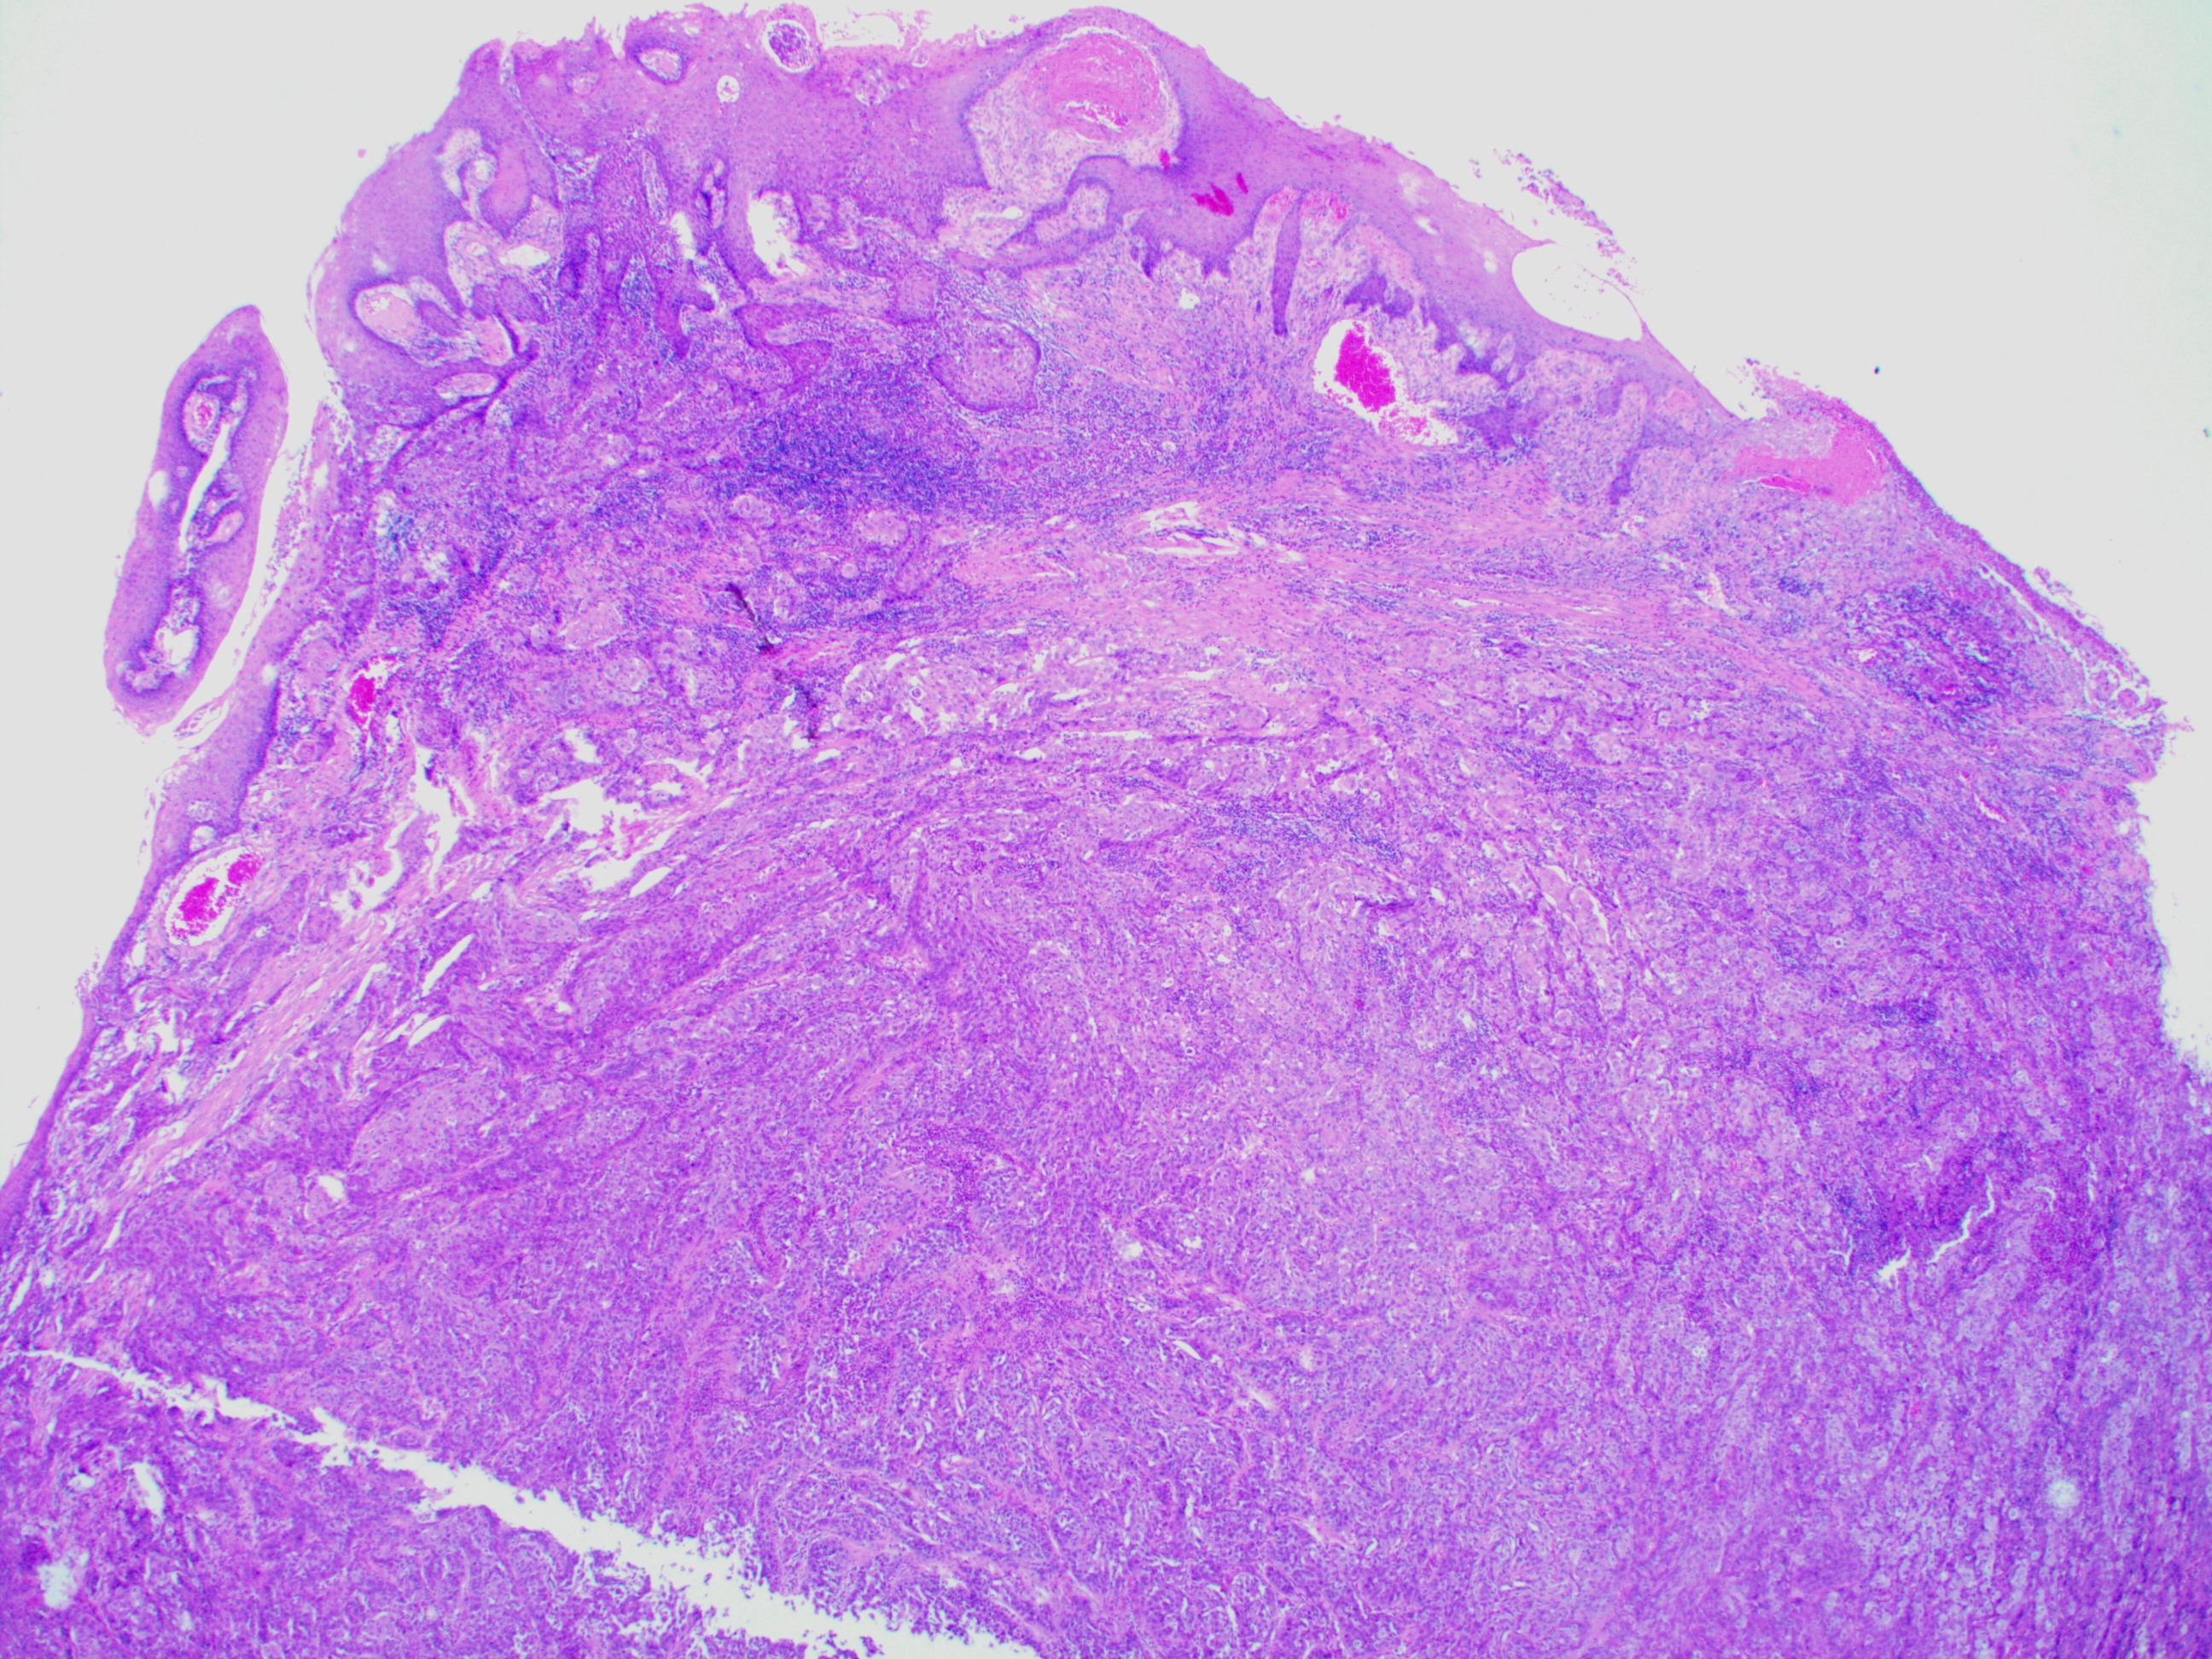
Image 1: H&E stain, original magnification x20.
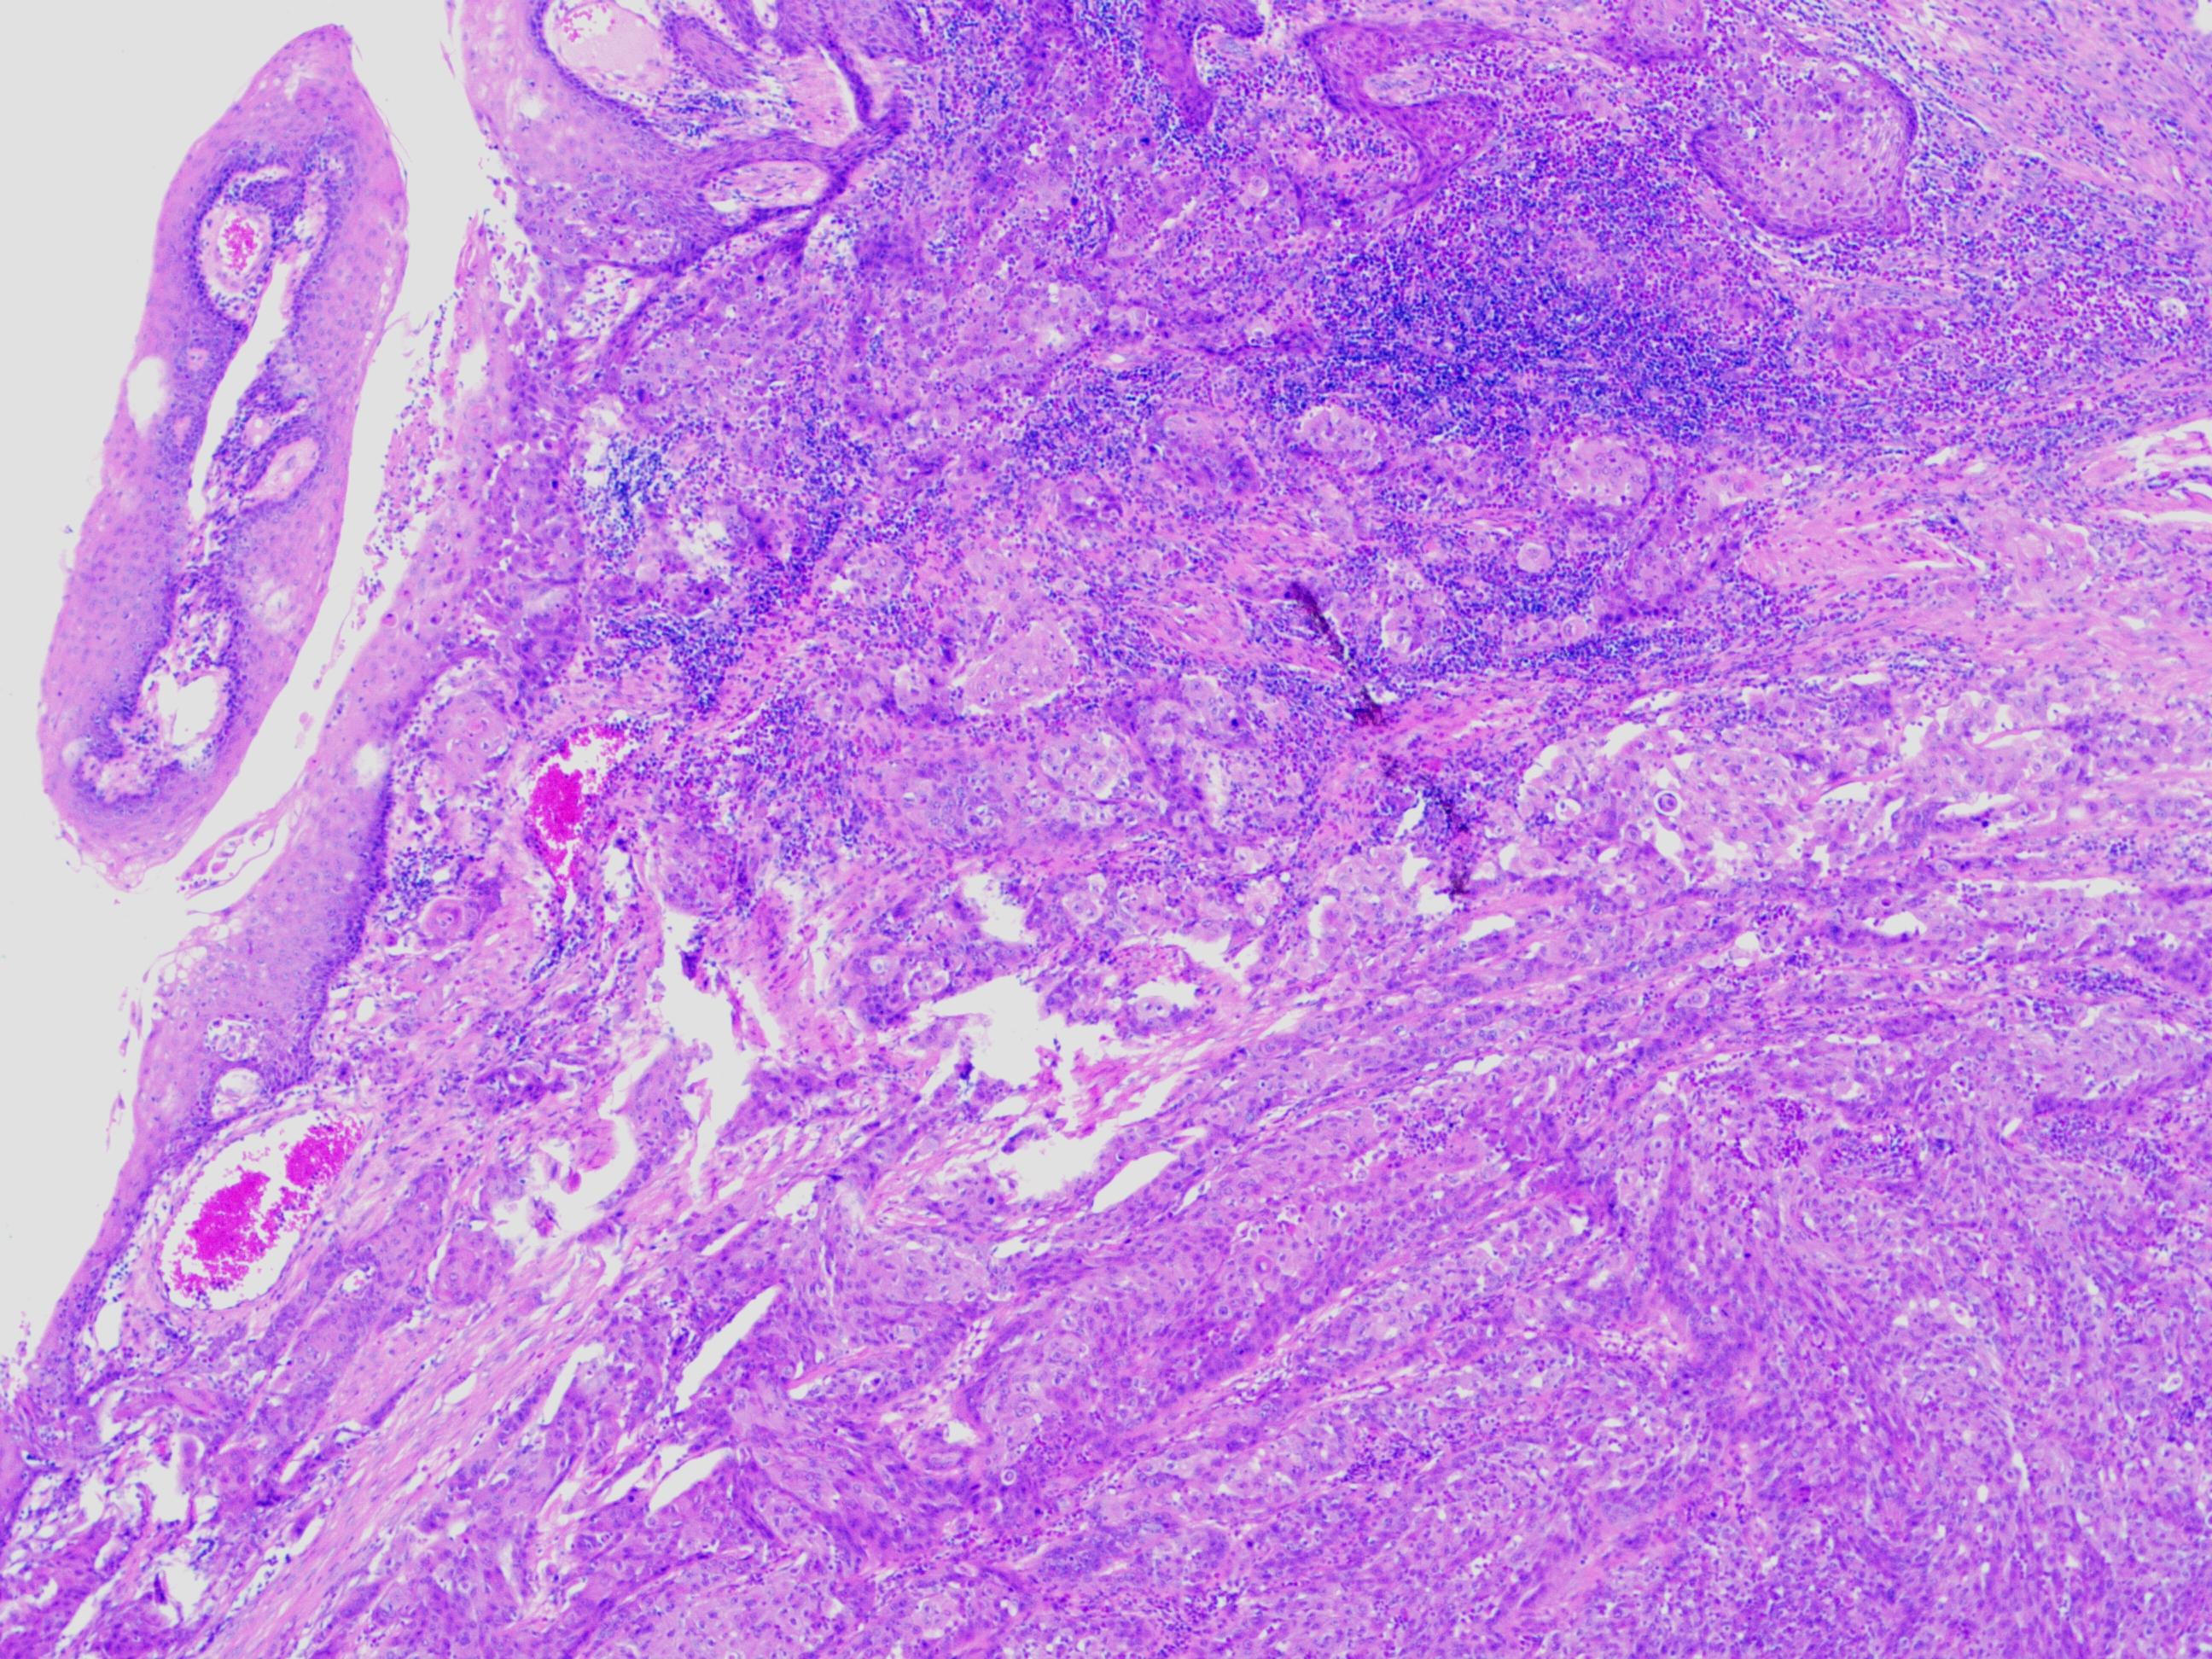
Image 2: H&E stain, original magnification x40.
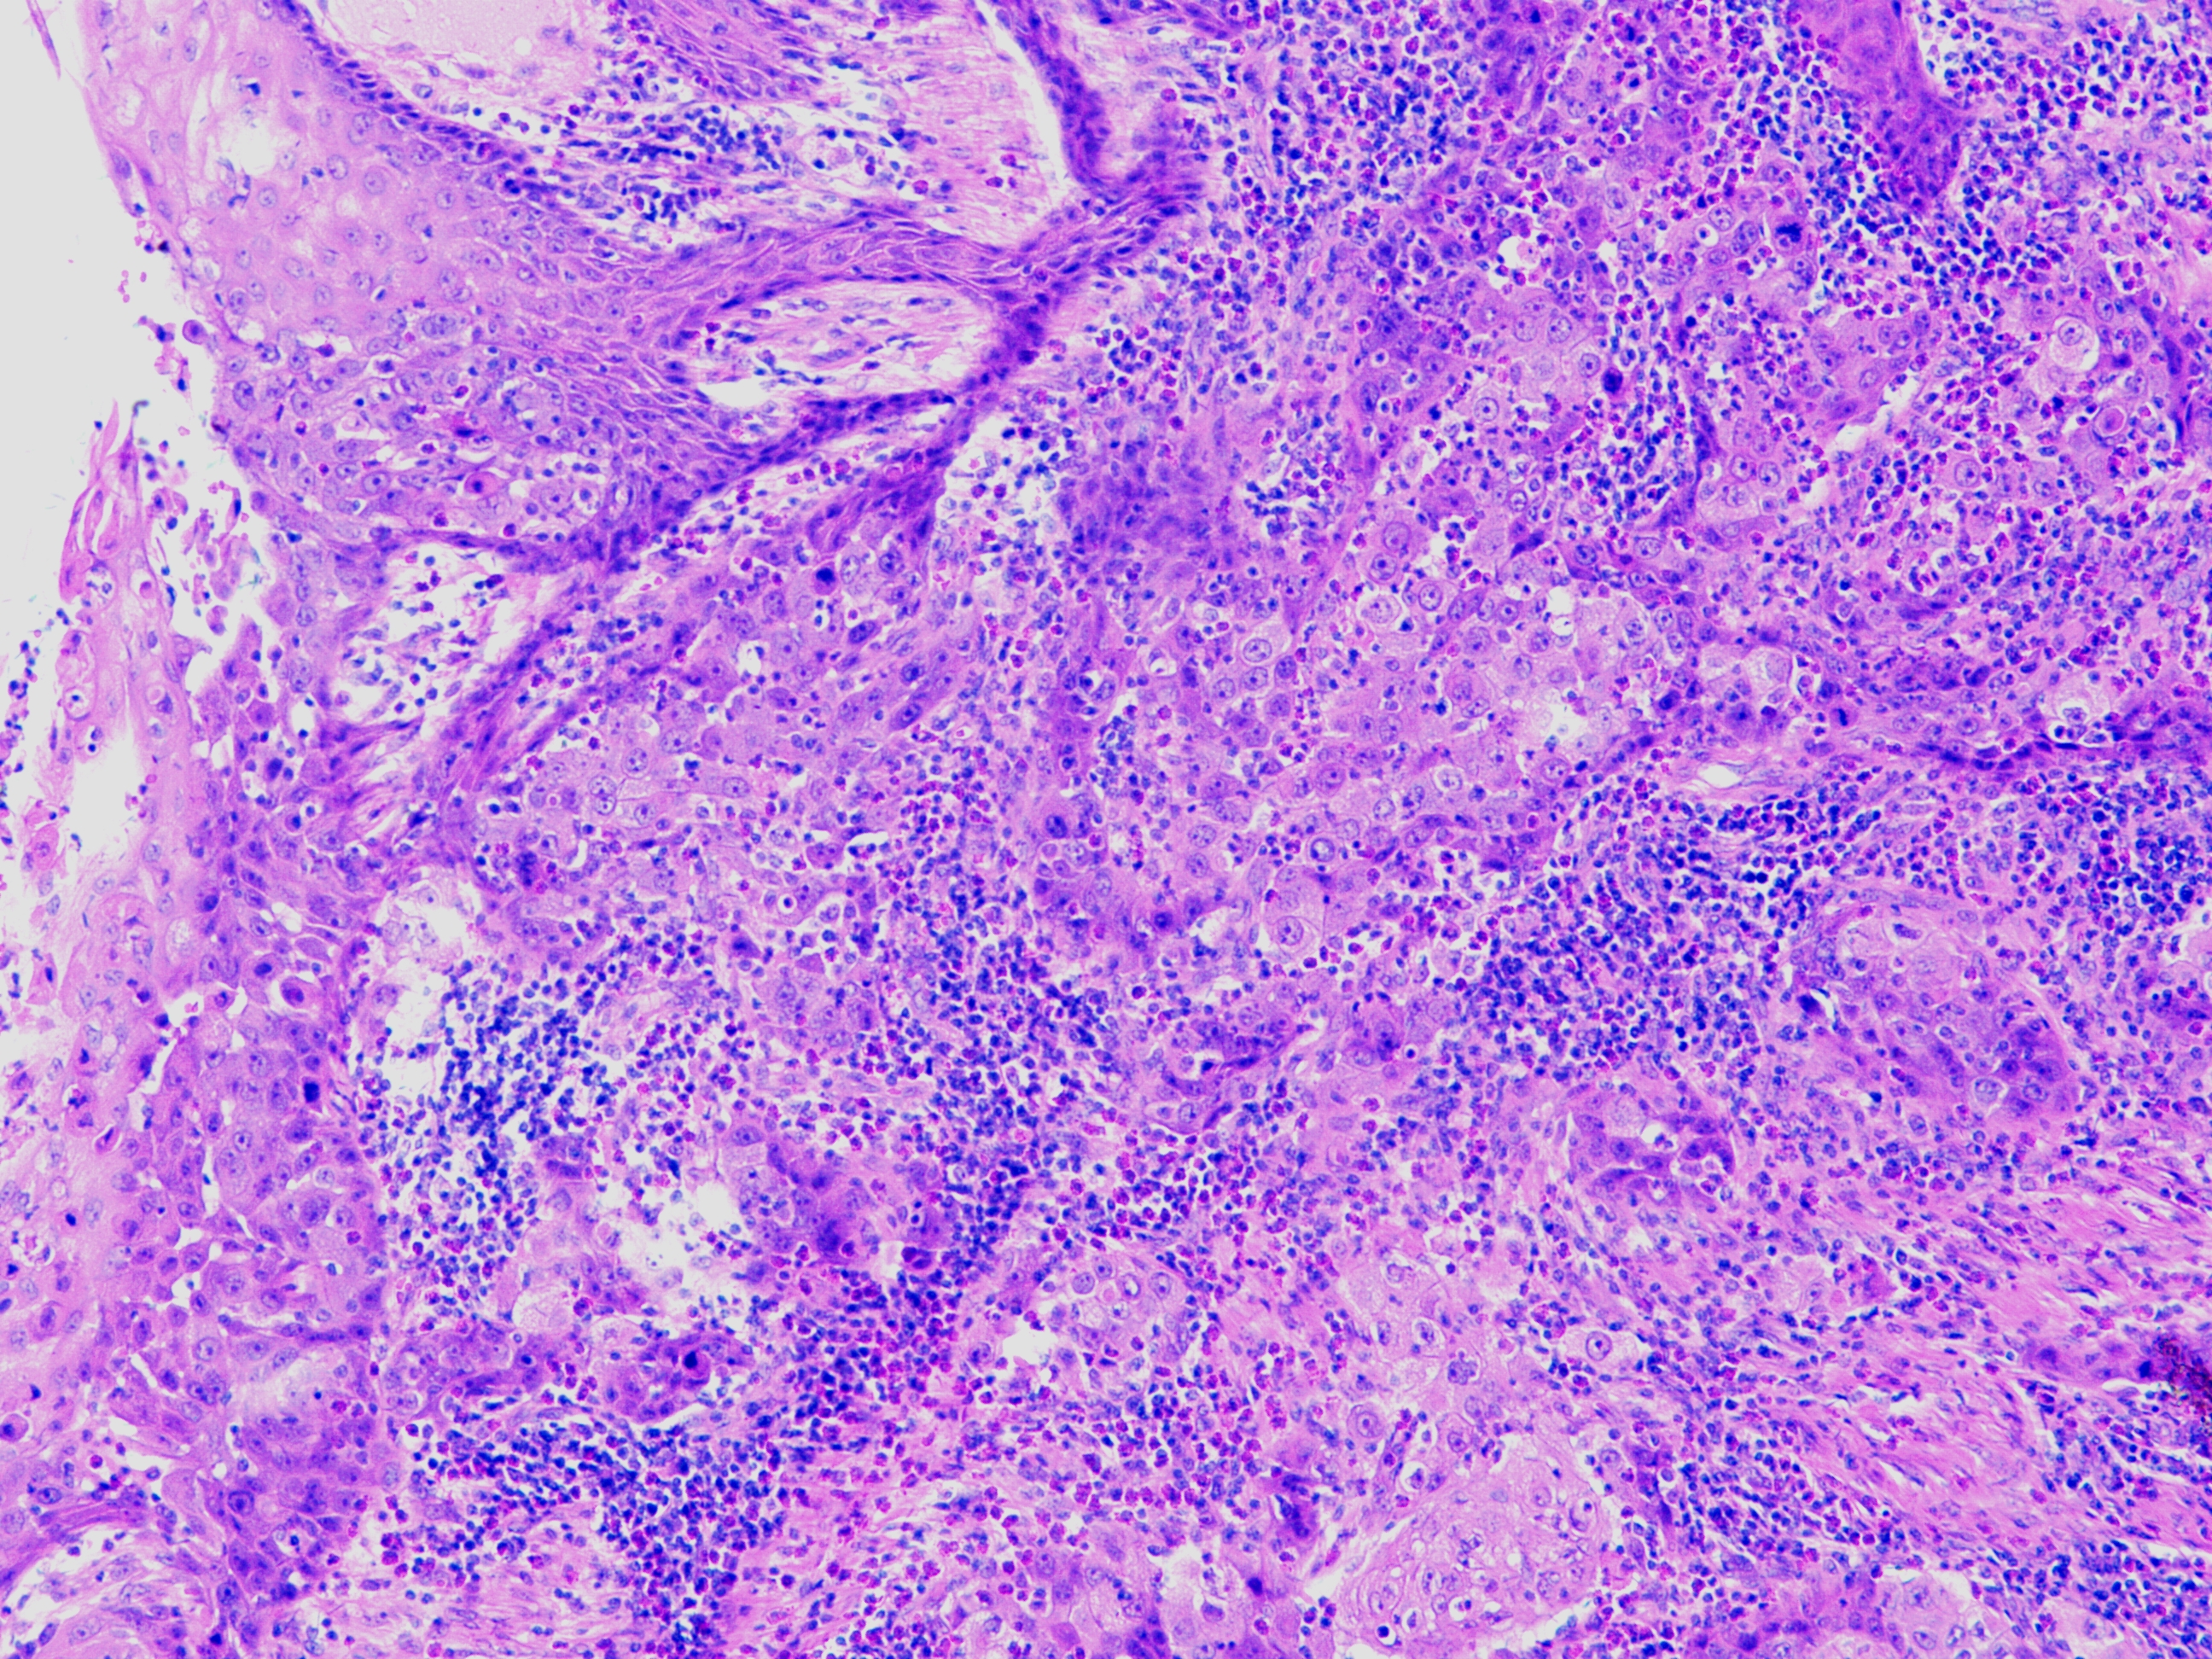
Image 3: H&E stain, original magnification x100.
H&E-stained tissue from a patient who had surgery for a lesion of the gingiva or jaw. The photos show the tumor.
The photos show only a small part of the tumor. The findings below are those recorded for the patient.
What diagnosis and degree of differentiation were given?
Poorly differentiated squamous cell carcinoma (G3).
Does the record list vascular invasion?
No, none was recorded.
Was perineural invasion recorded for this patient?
No.
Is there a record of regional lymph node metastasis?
Yes, this was recorded.
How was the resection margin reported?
Clear of tumor.